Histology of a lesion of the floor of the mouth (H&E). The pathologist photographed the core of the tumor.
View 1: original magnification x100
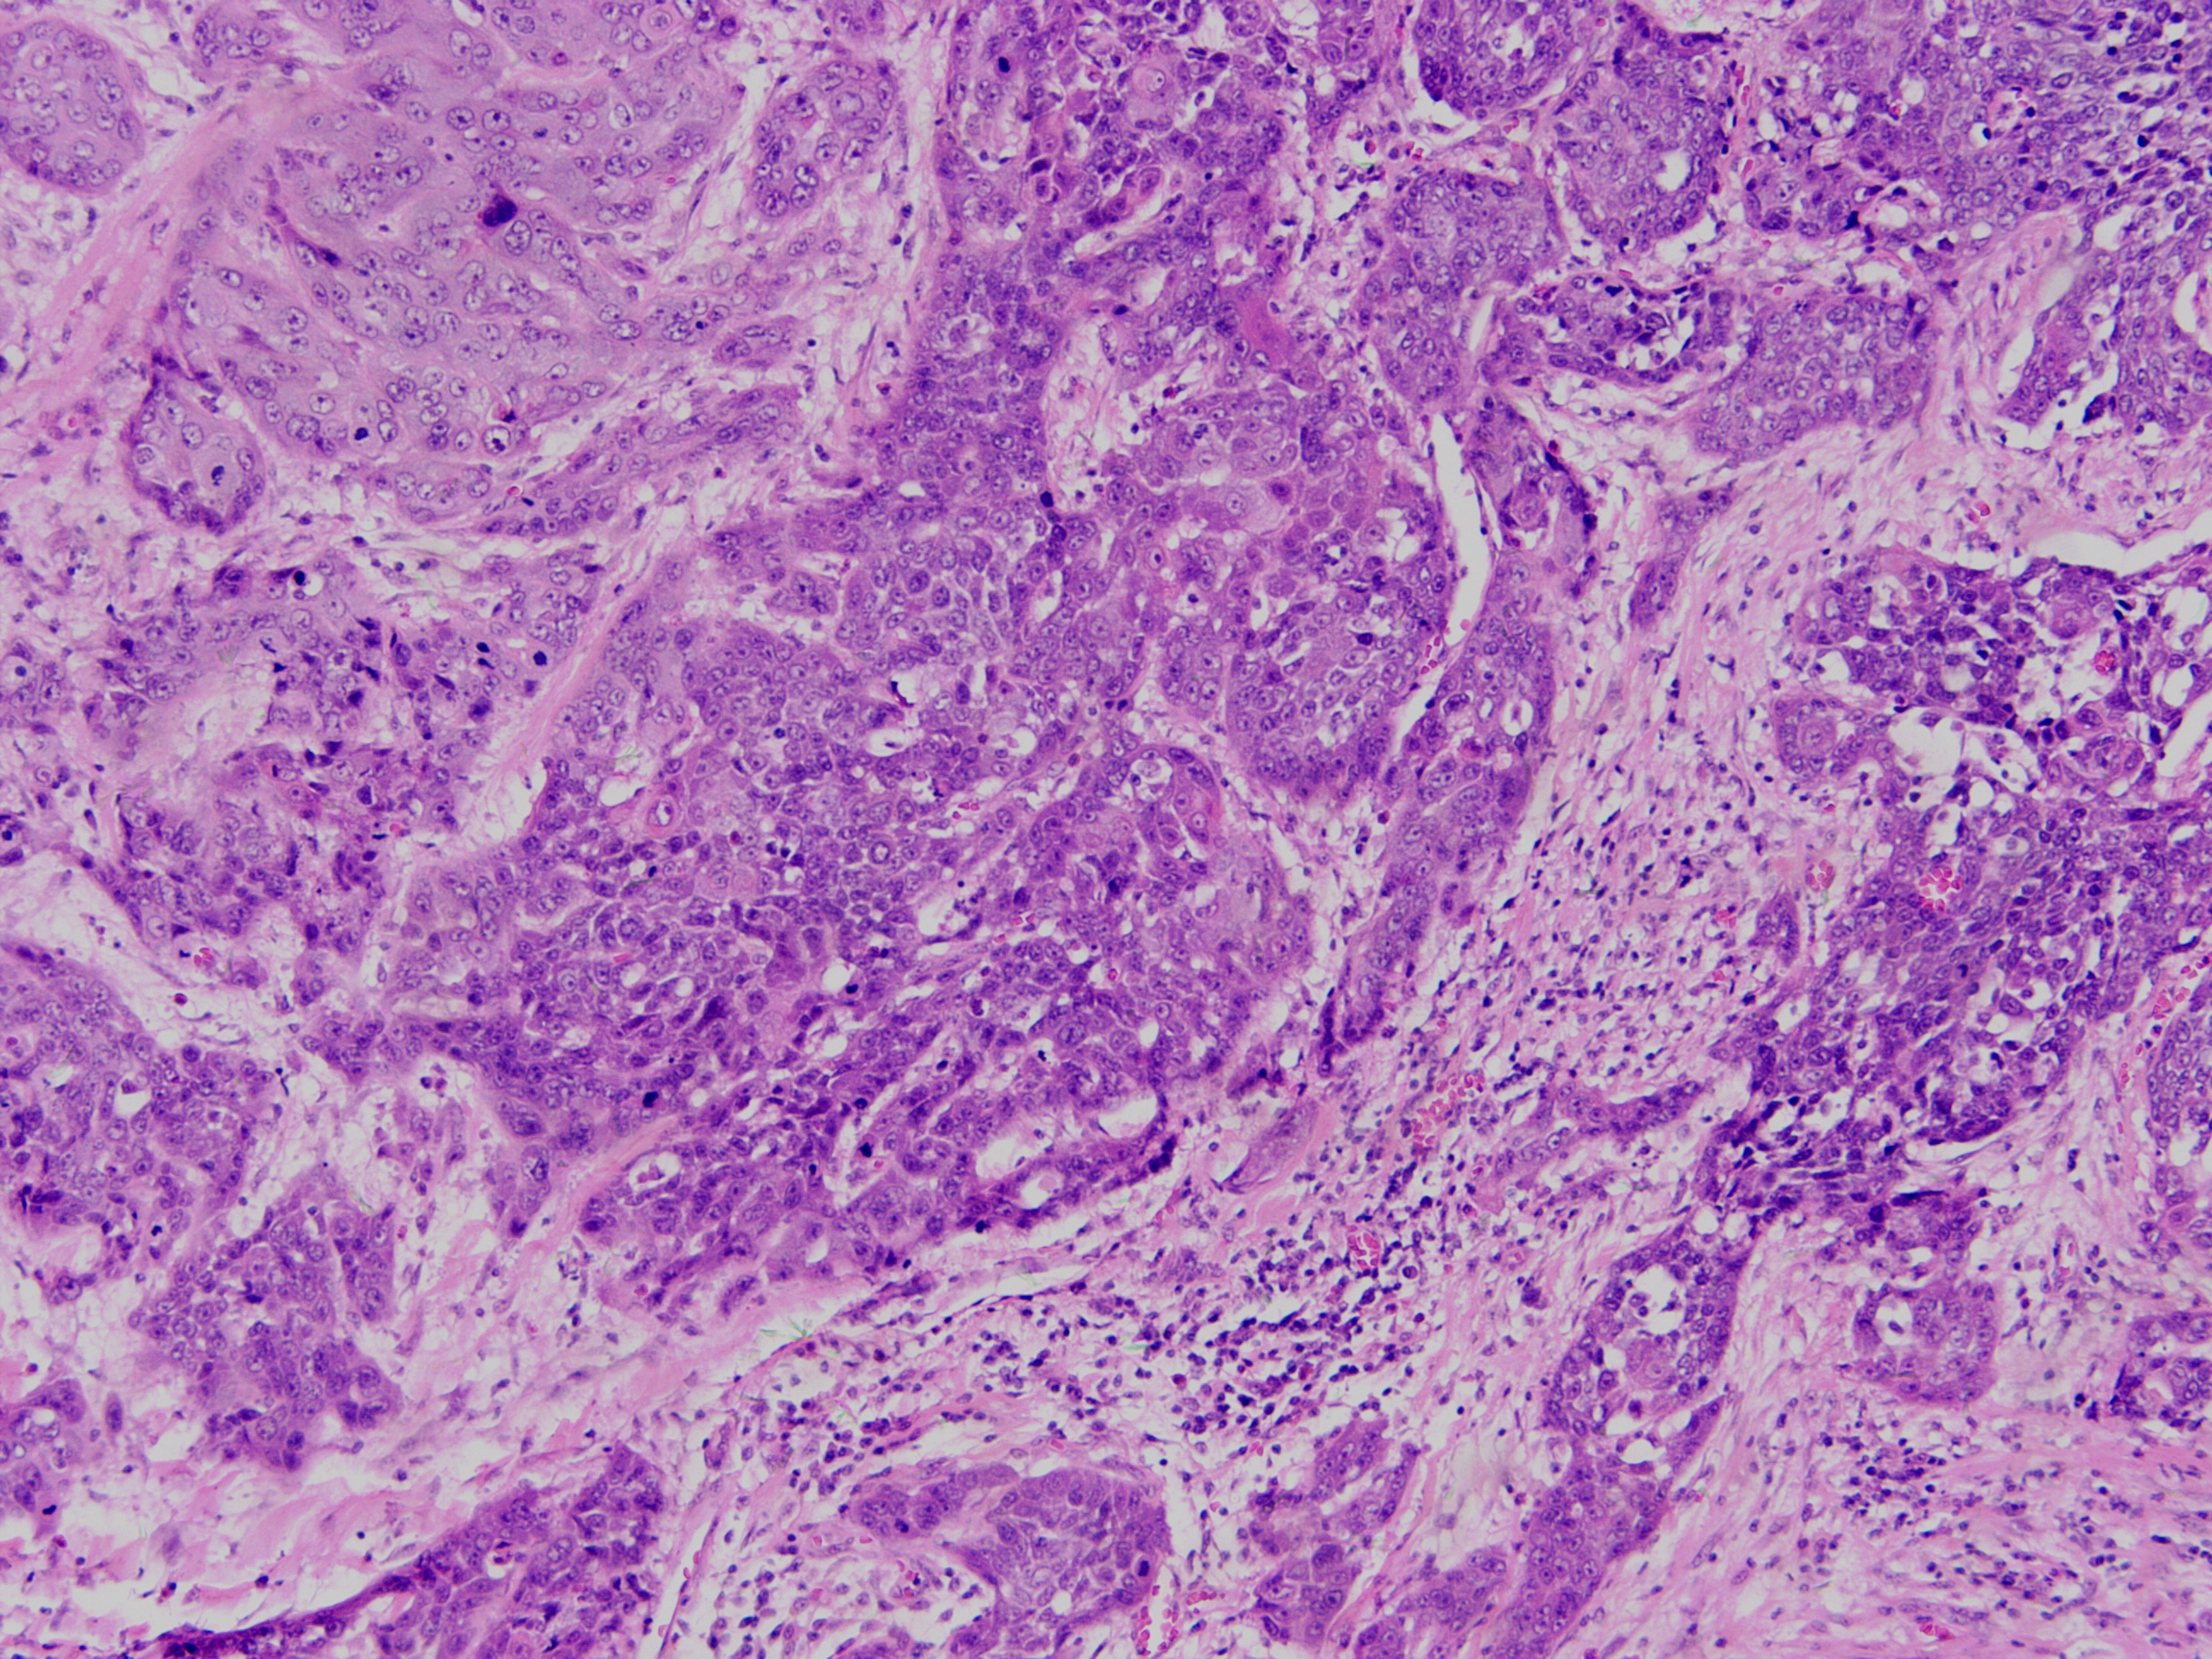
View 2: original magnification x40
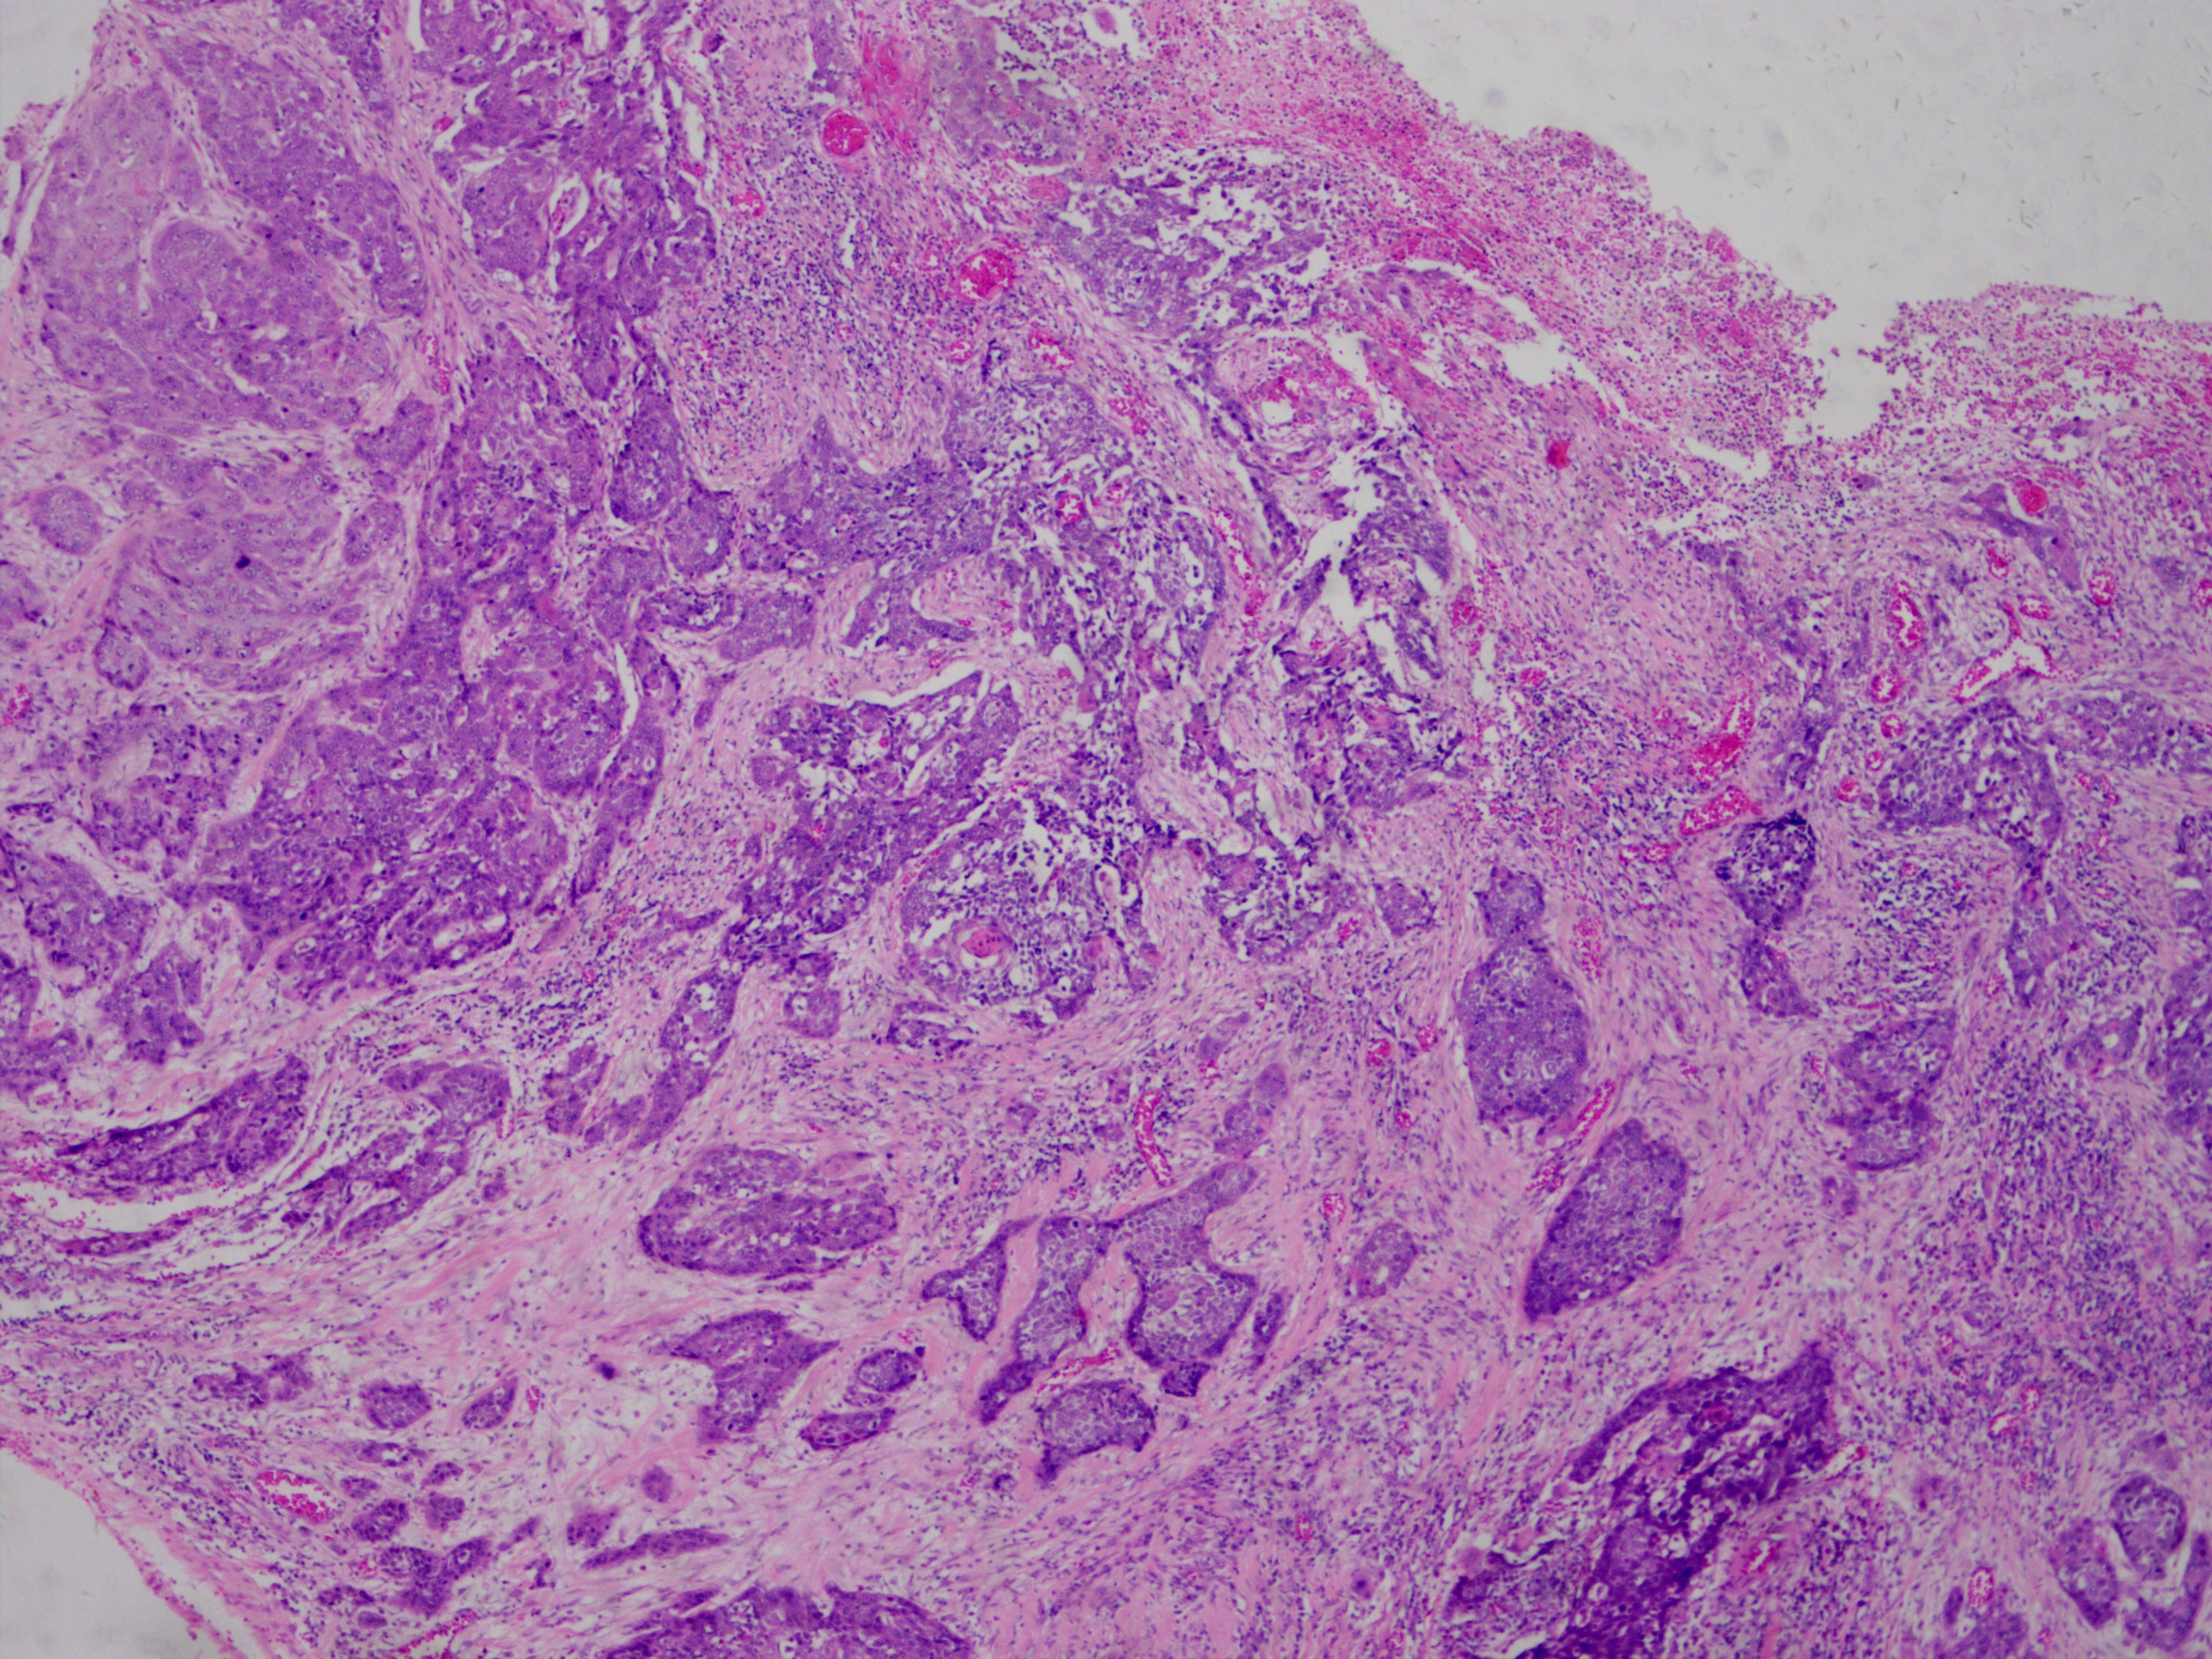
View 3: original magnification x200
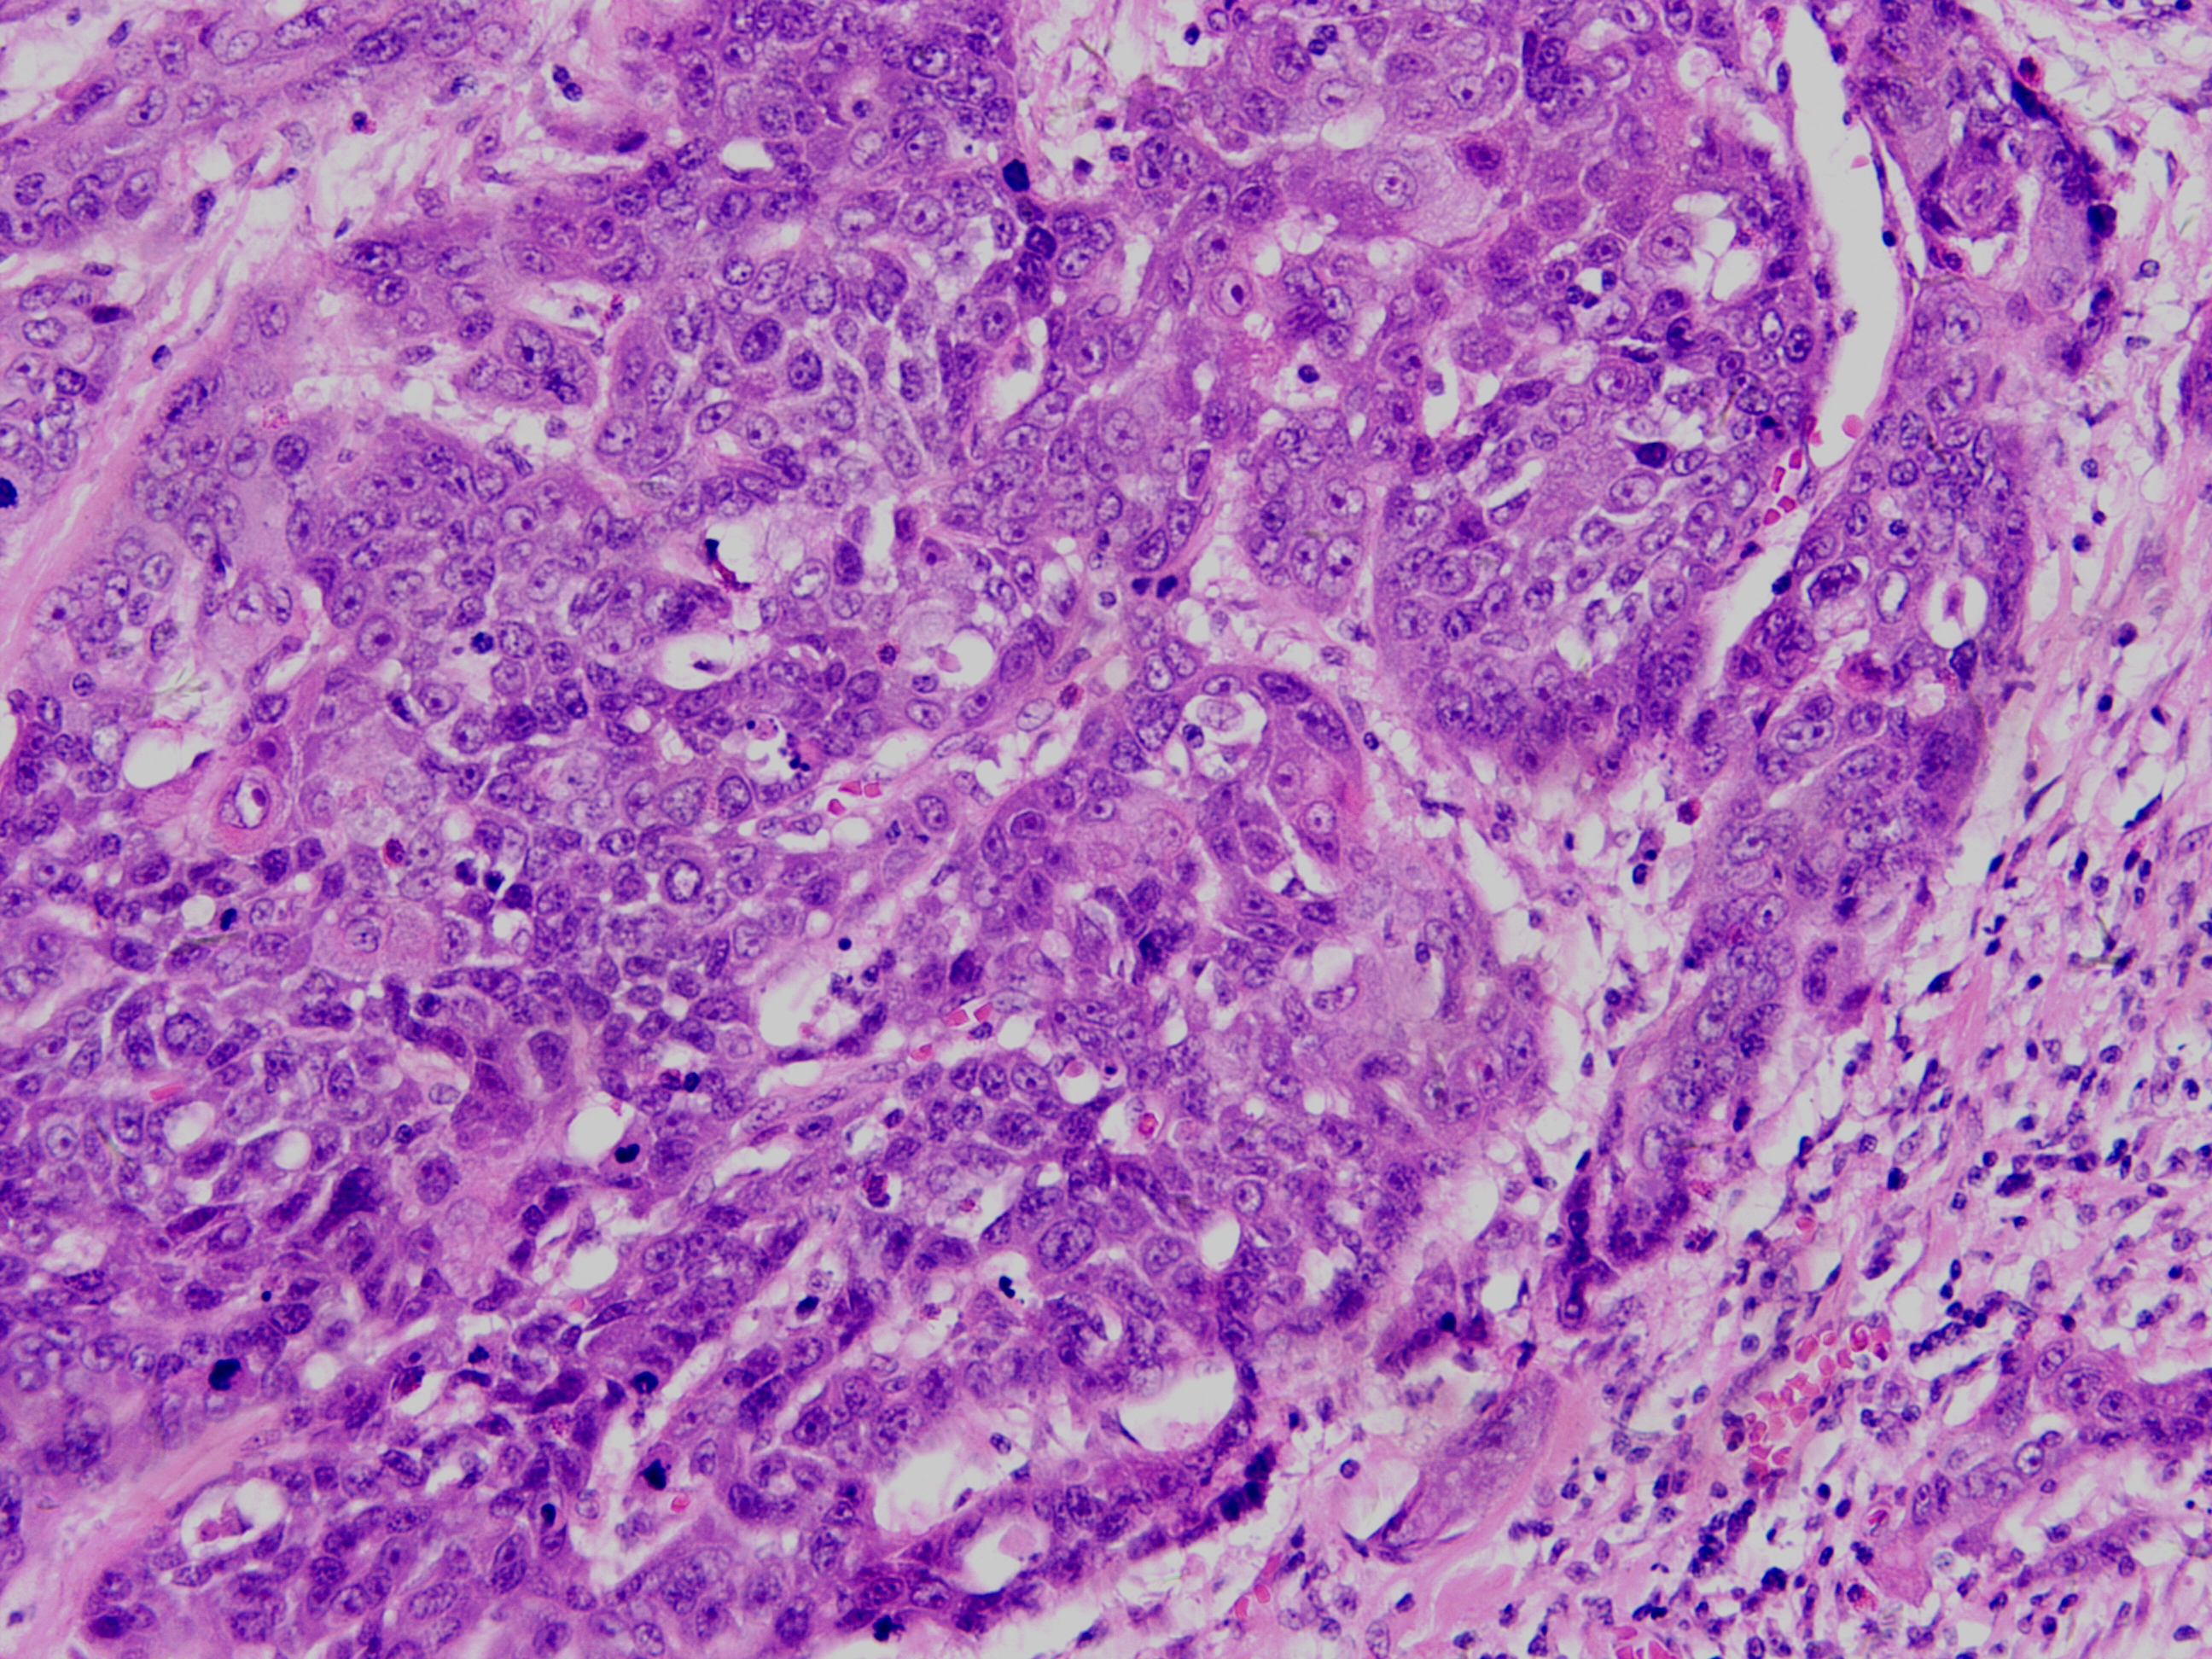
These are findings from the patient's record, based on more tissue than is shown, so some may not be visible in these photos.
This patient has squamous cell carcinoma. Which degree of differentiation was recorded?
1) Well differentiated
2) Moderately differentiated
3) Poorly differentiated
Answer: 2) Moderately differentiated.
The record notes metastasis to head and neck lymph nodes. The record does not list perineural invasion or vascular invasion. The record gives the surgical margin as negative.